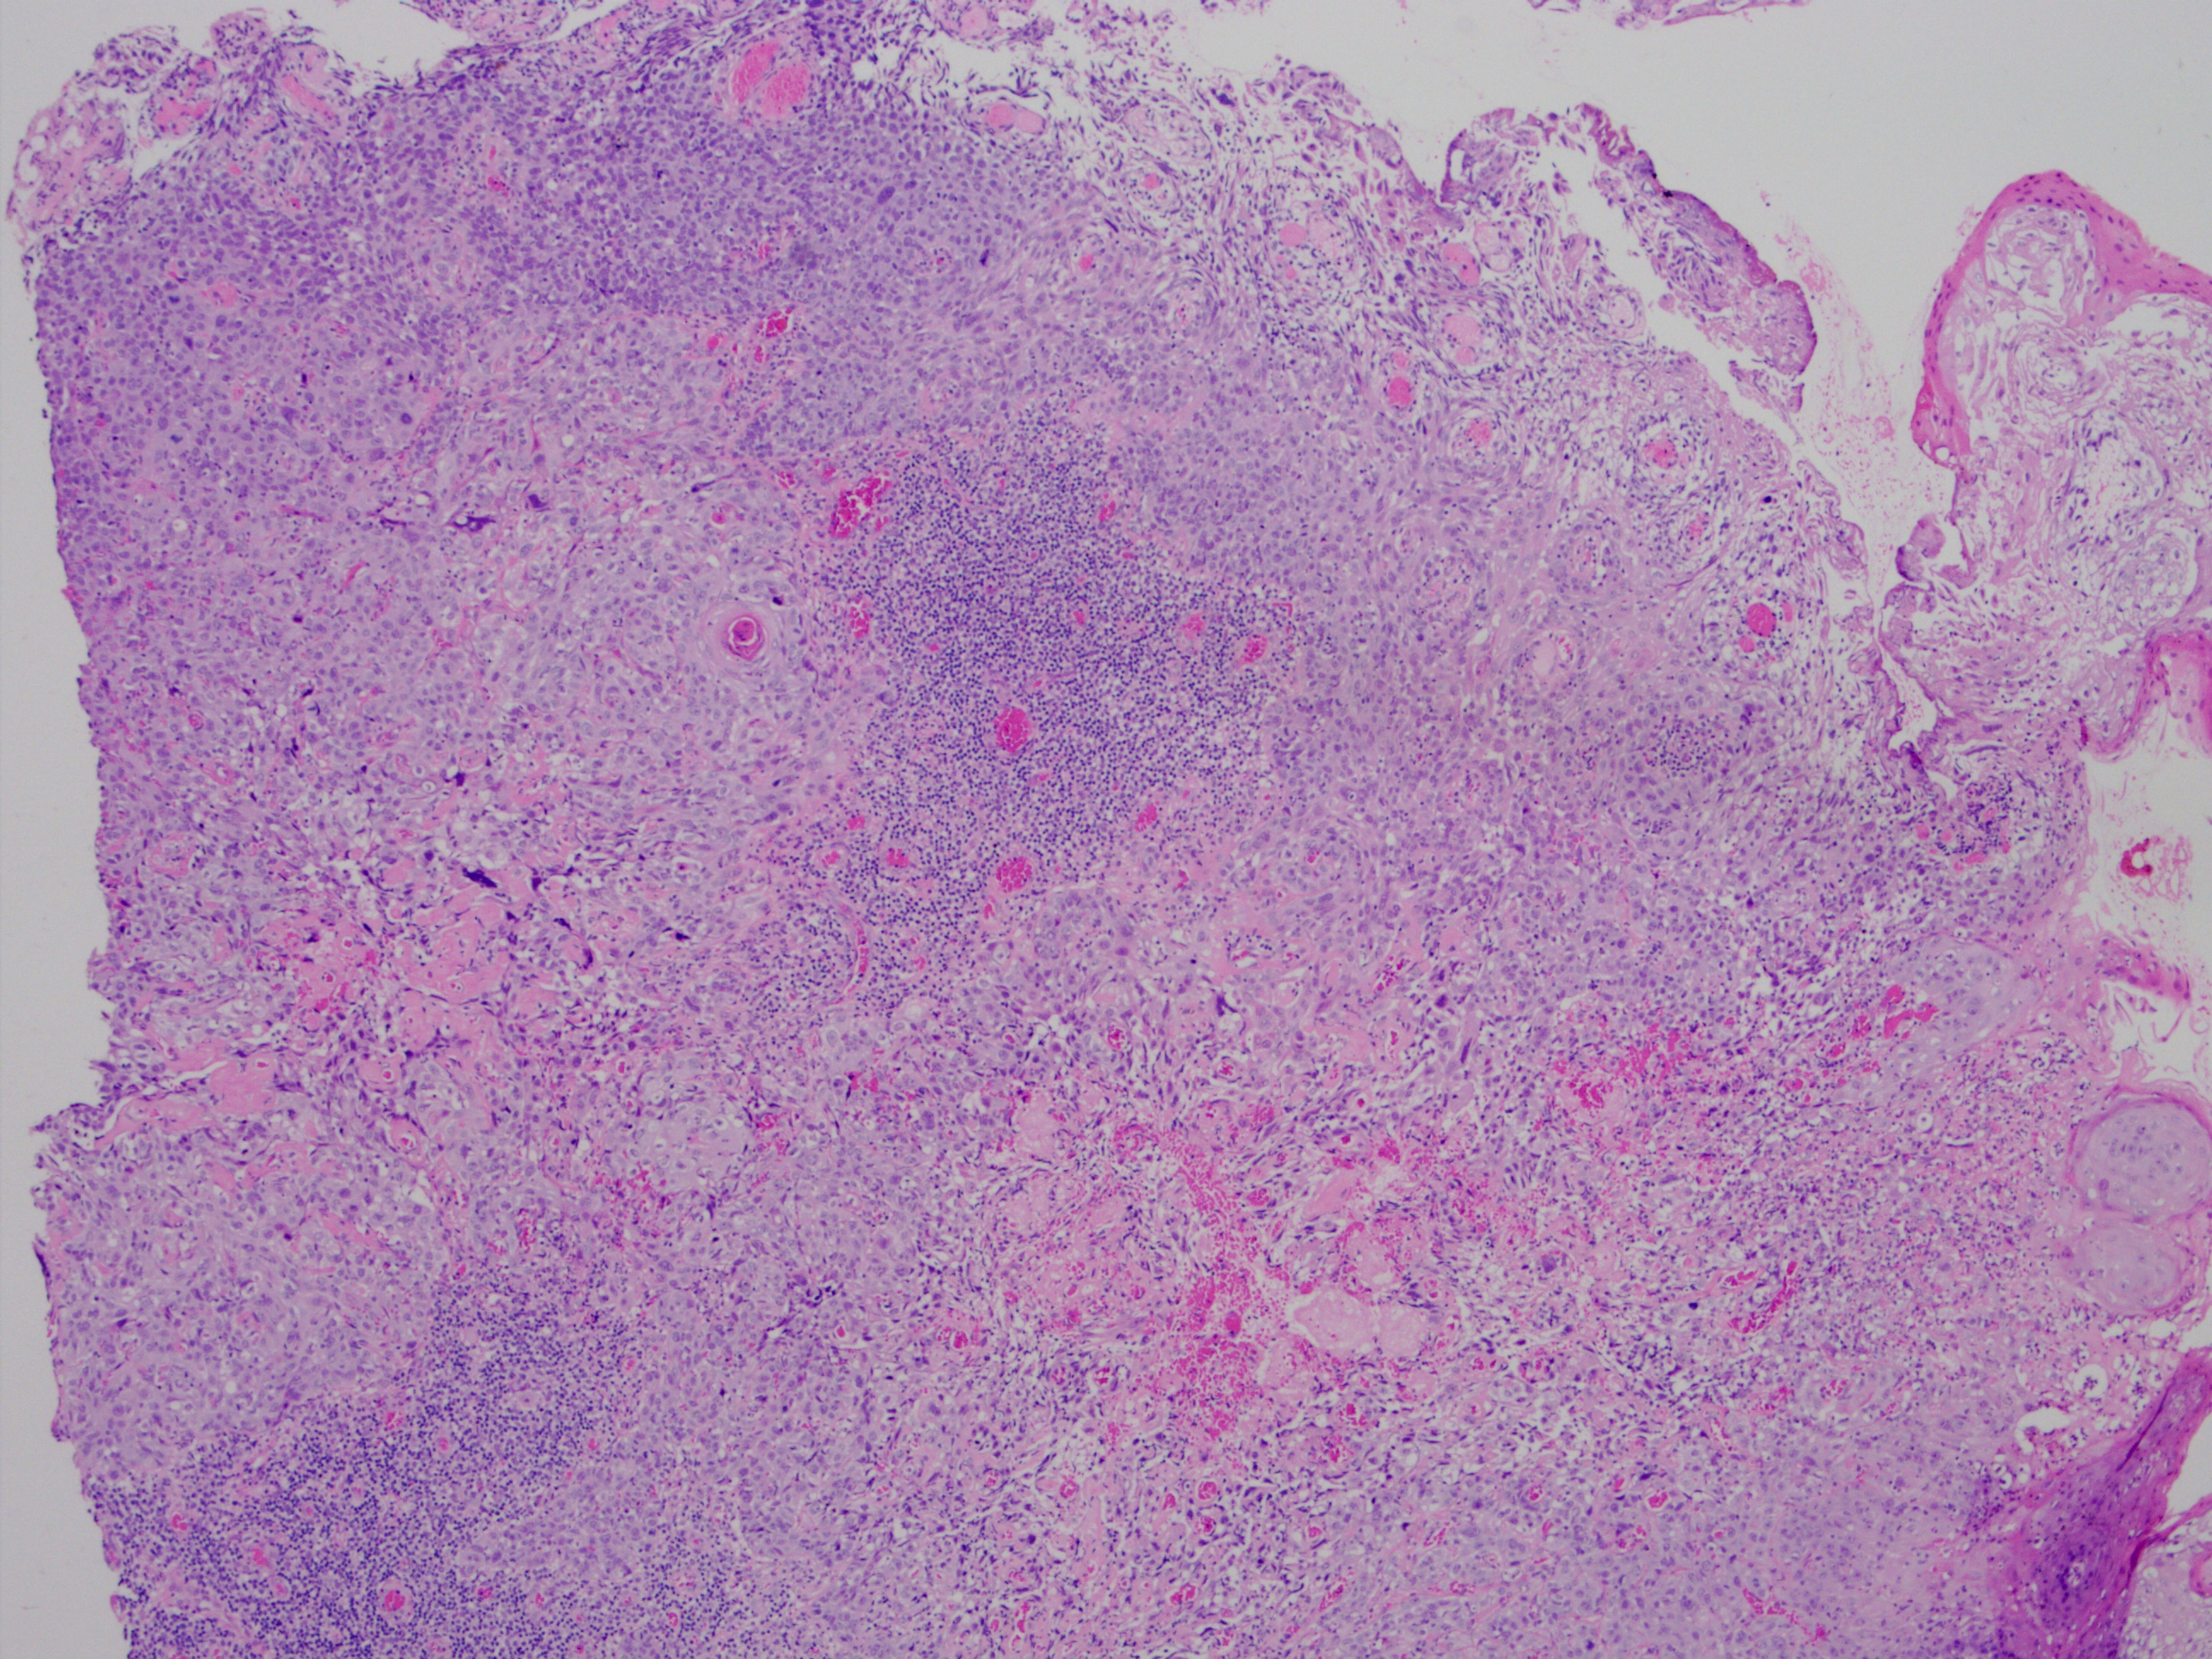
(H&E, ×40)
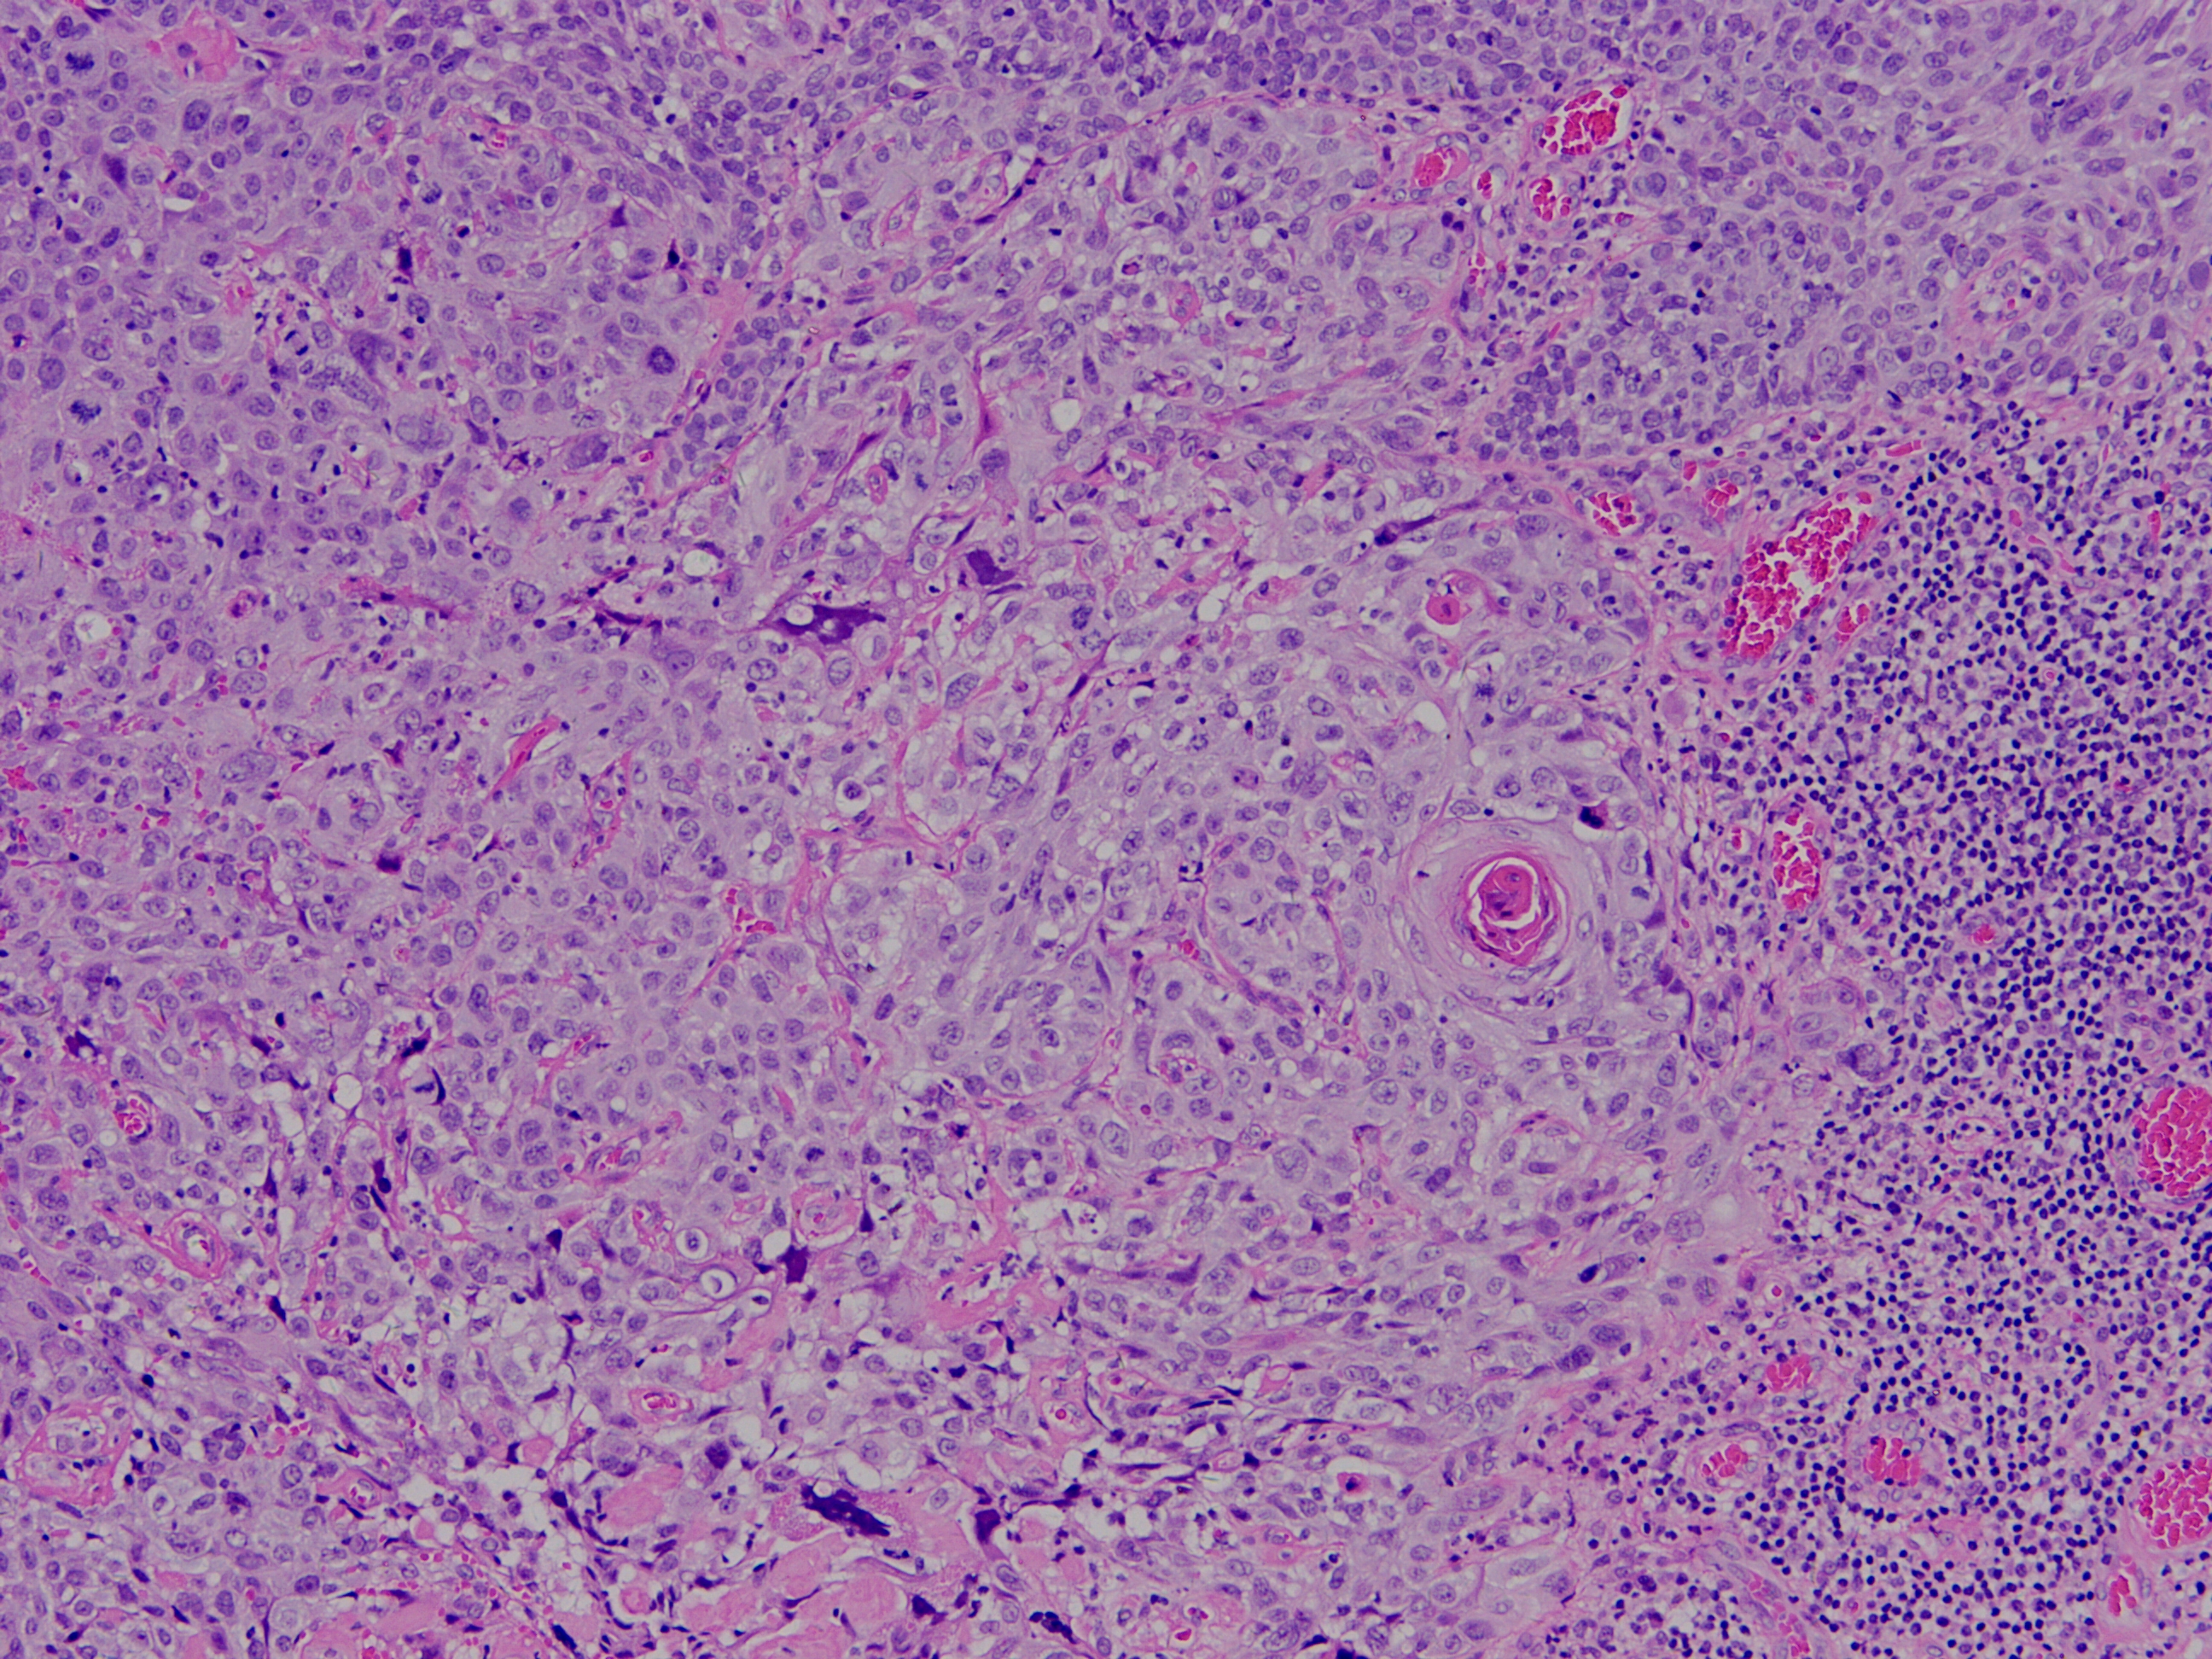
(H&E, ×100)
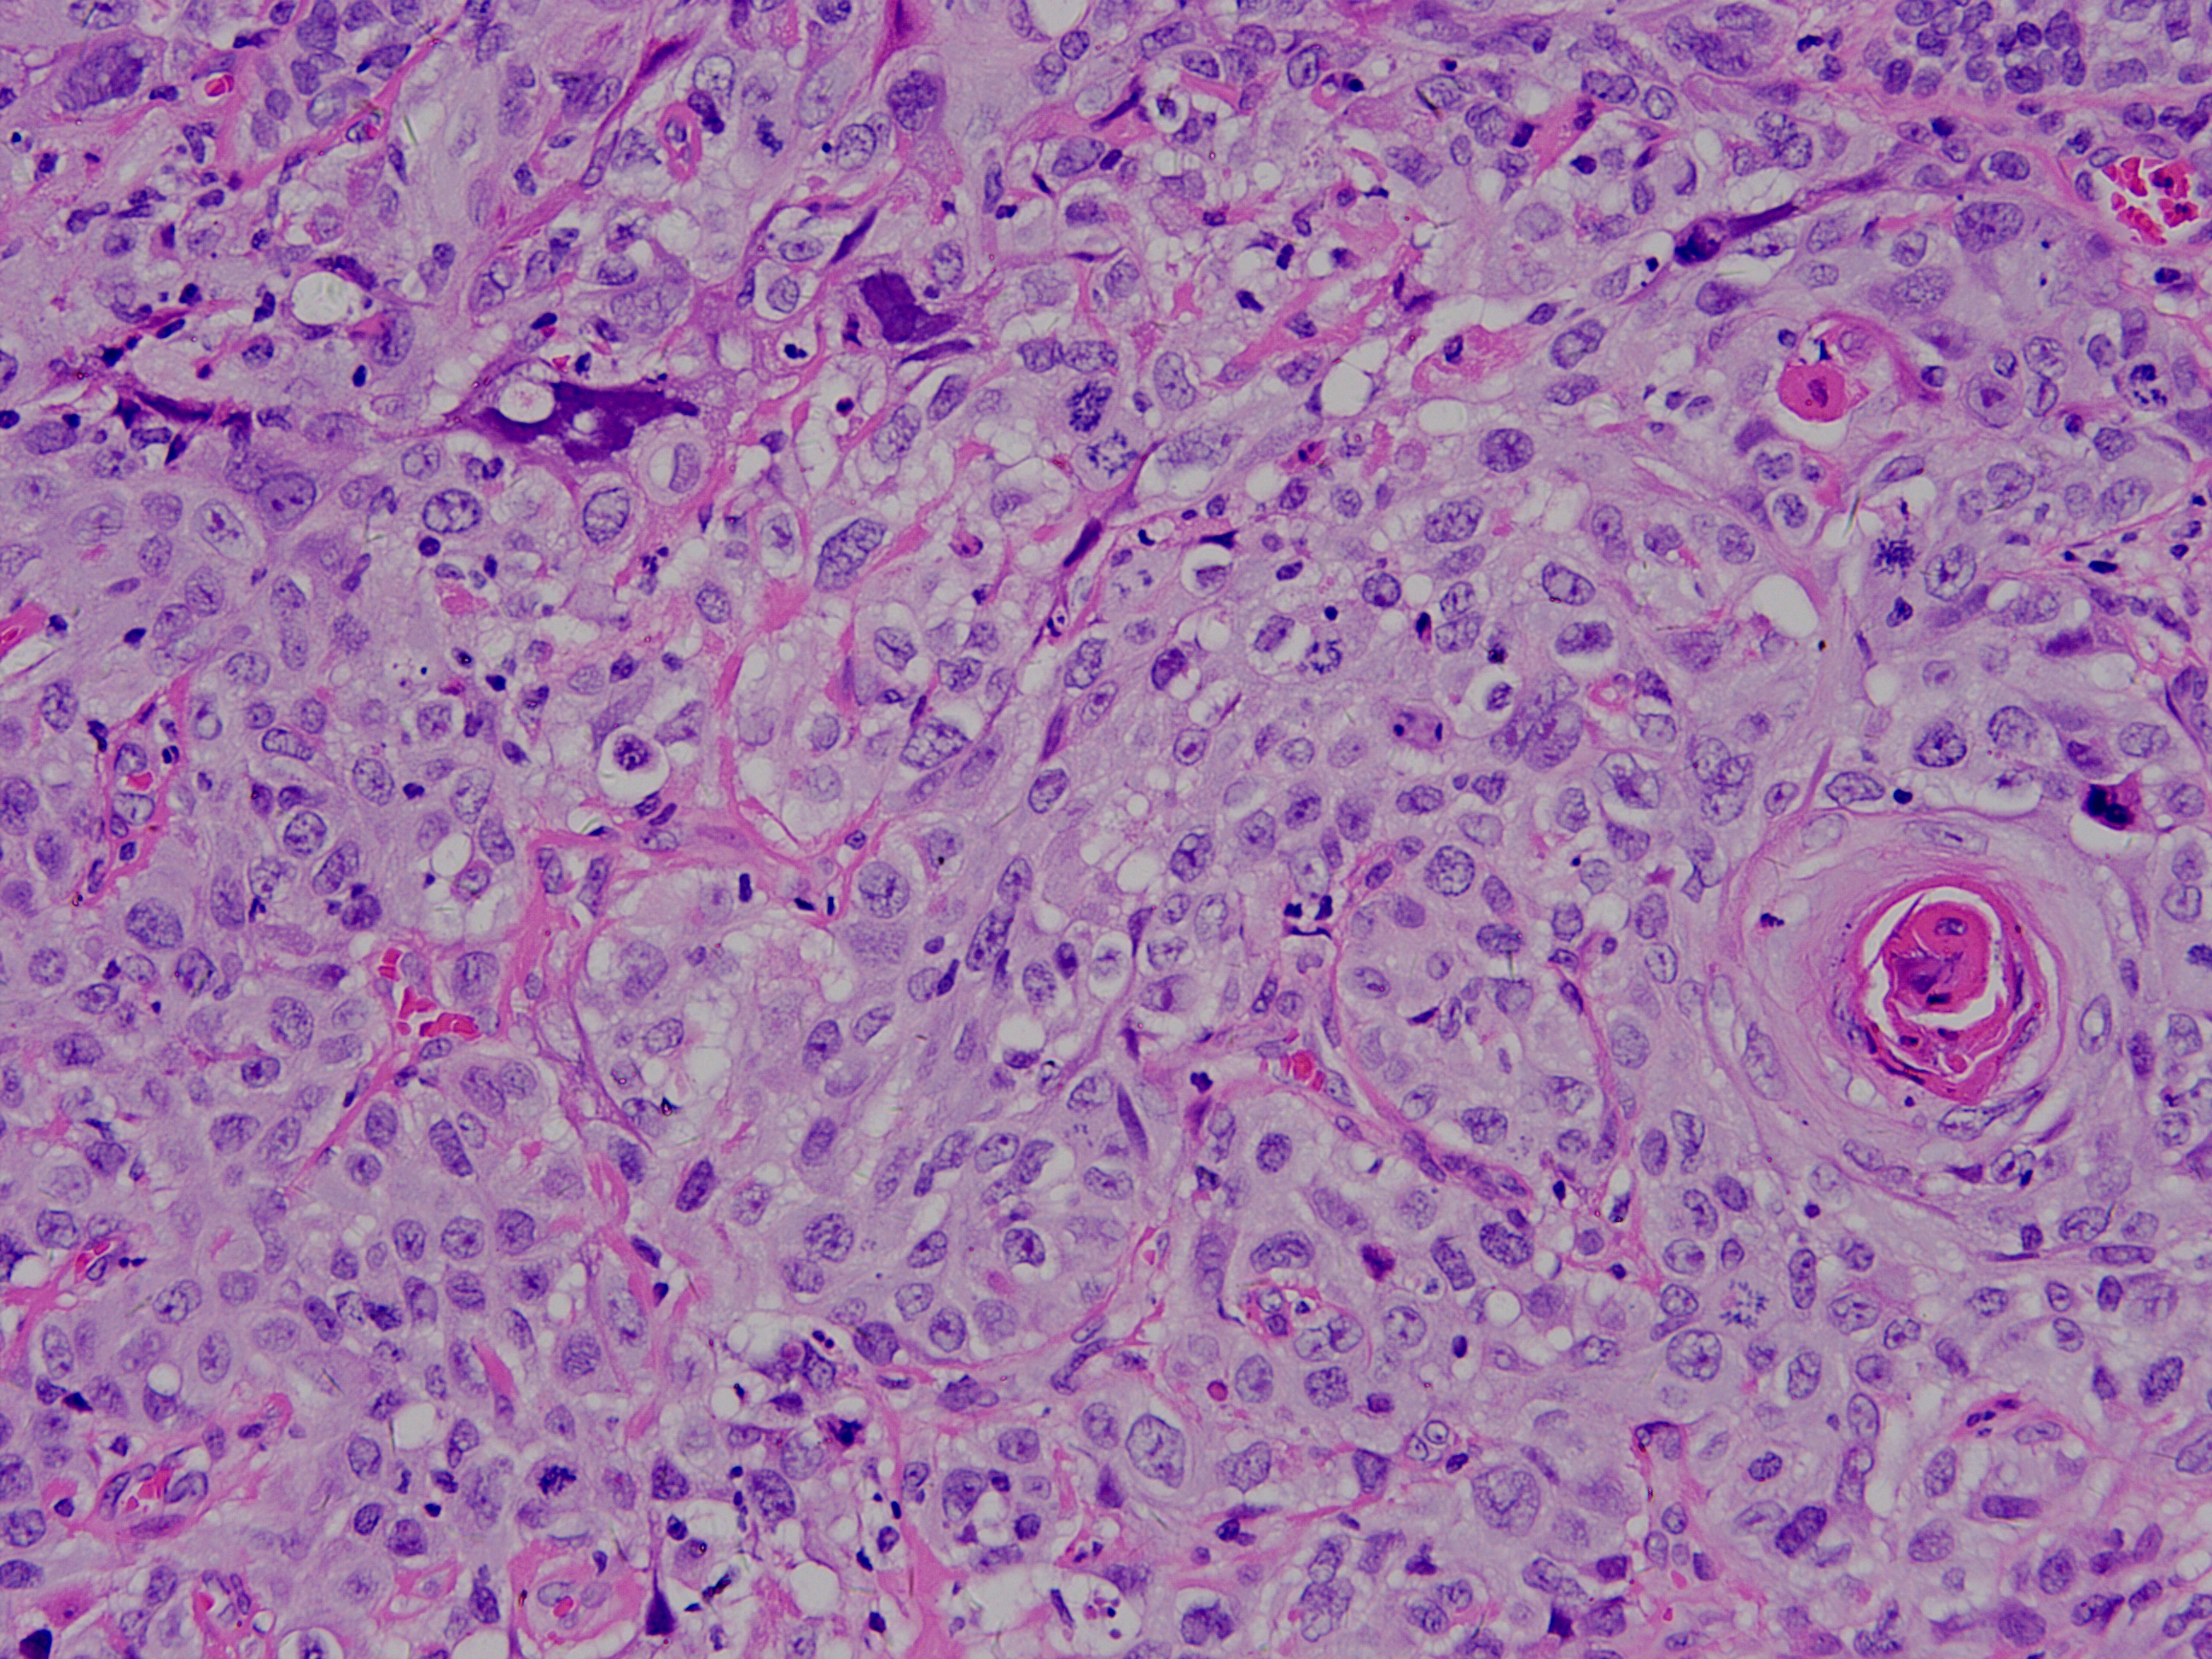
(H&E, ×200)
Histology of a lesion of the tongue (H&E). The pathologist photographed the lesion.
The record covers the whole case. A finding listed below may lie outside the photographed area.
Diagnosis: squamous cell carcinoma
Tumor differentiation: moderately differentiated
Perineural invasion: not recorded
Vascular invasion: not recorded
Regional lymph node metastasis: recorded
Surgical margin: negative